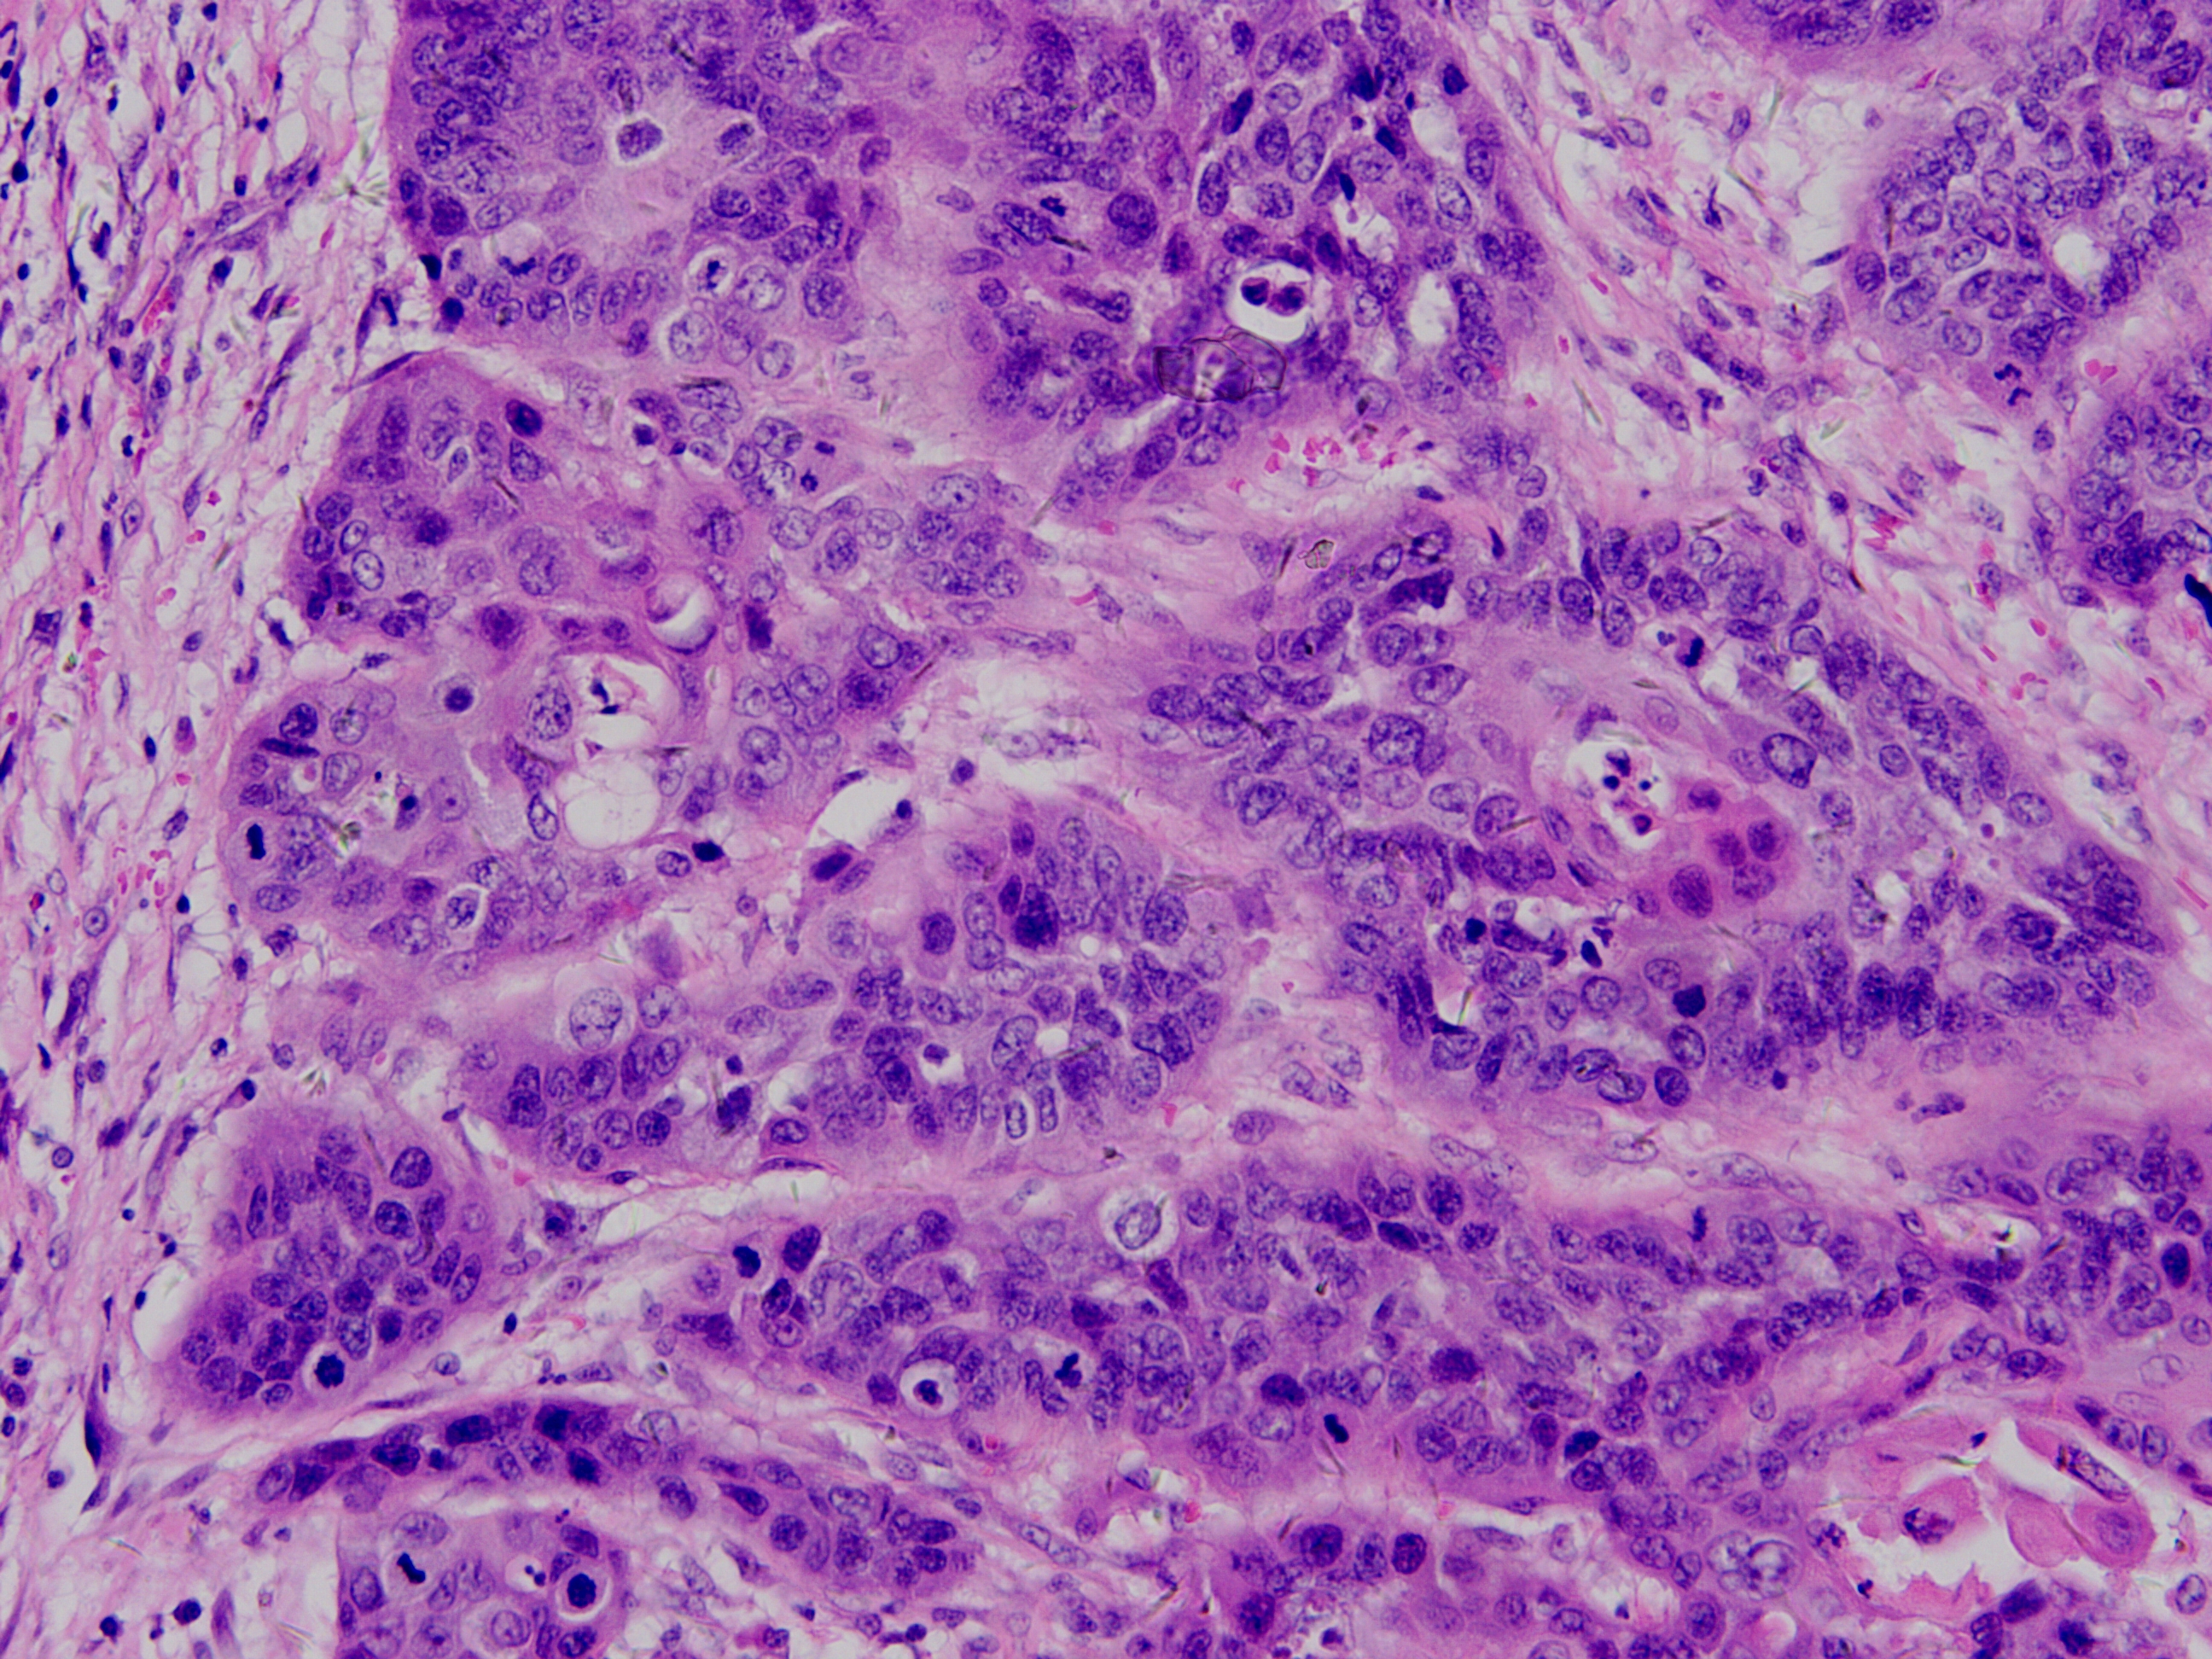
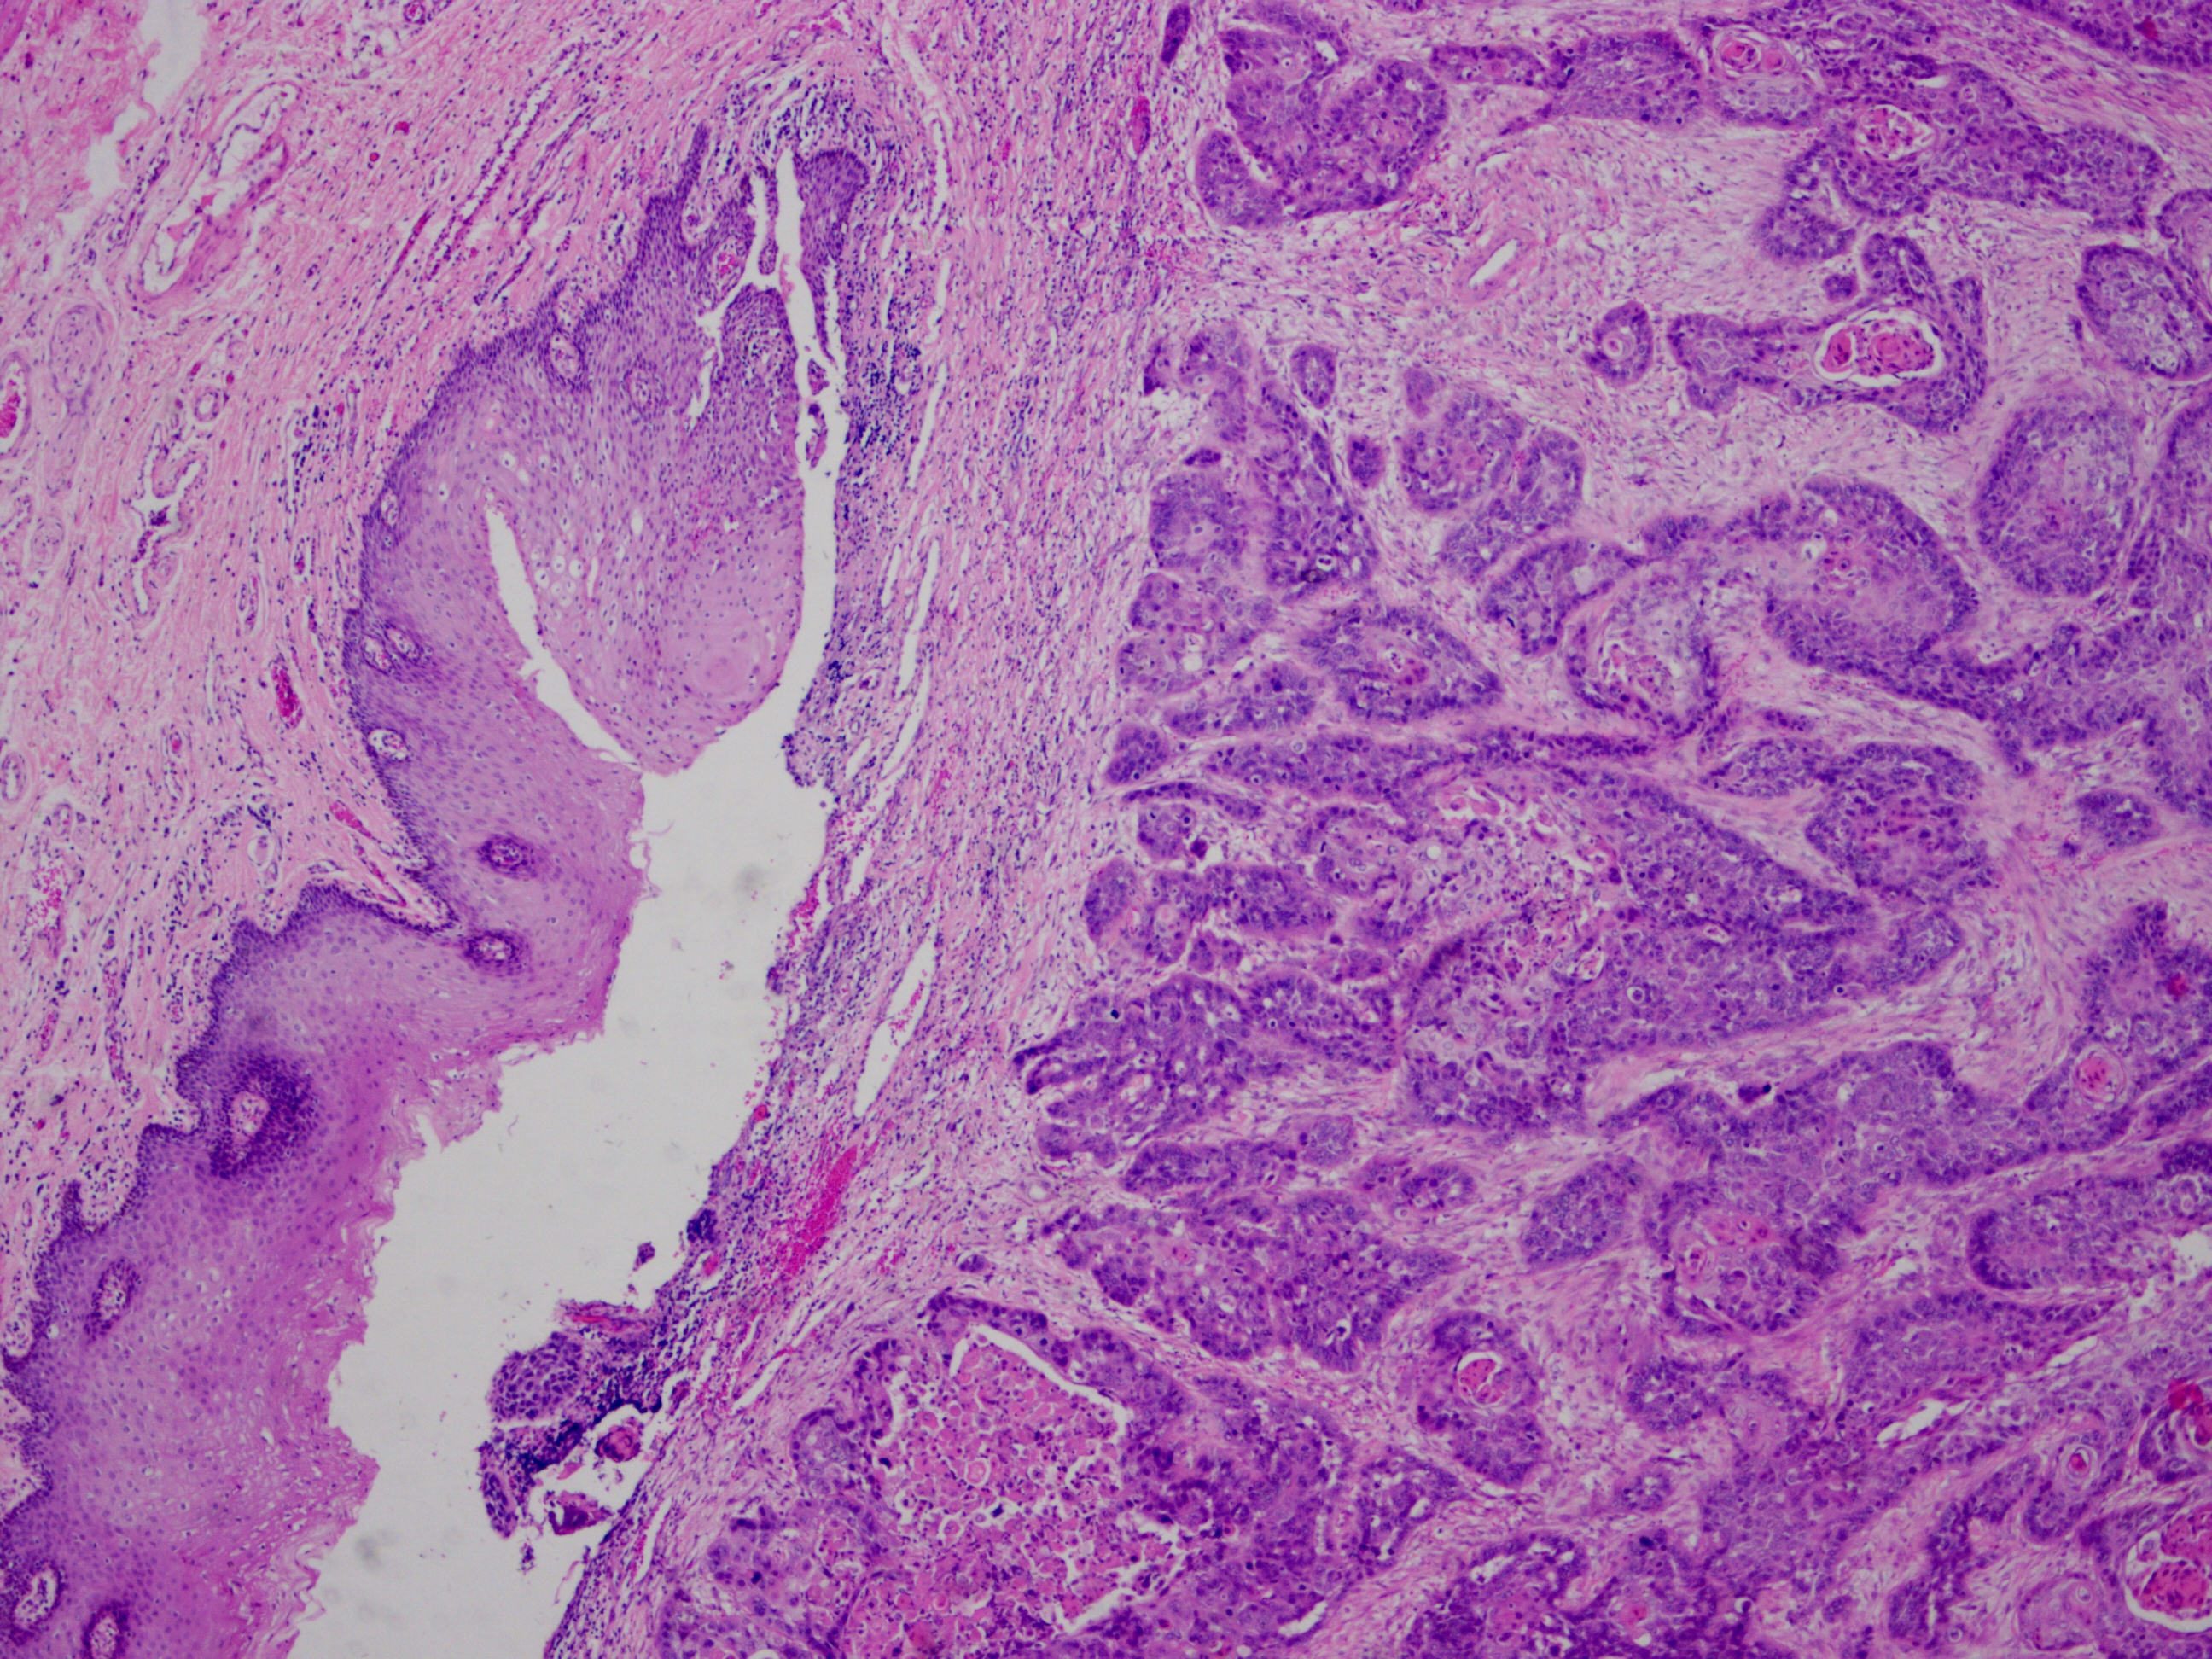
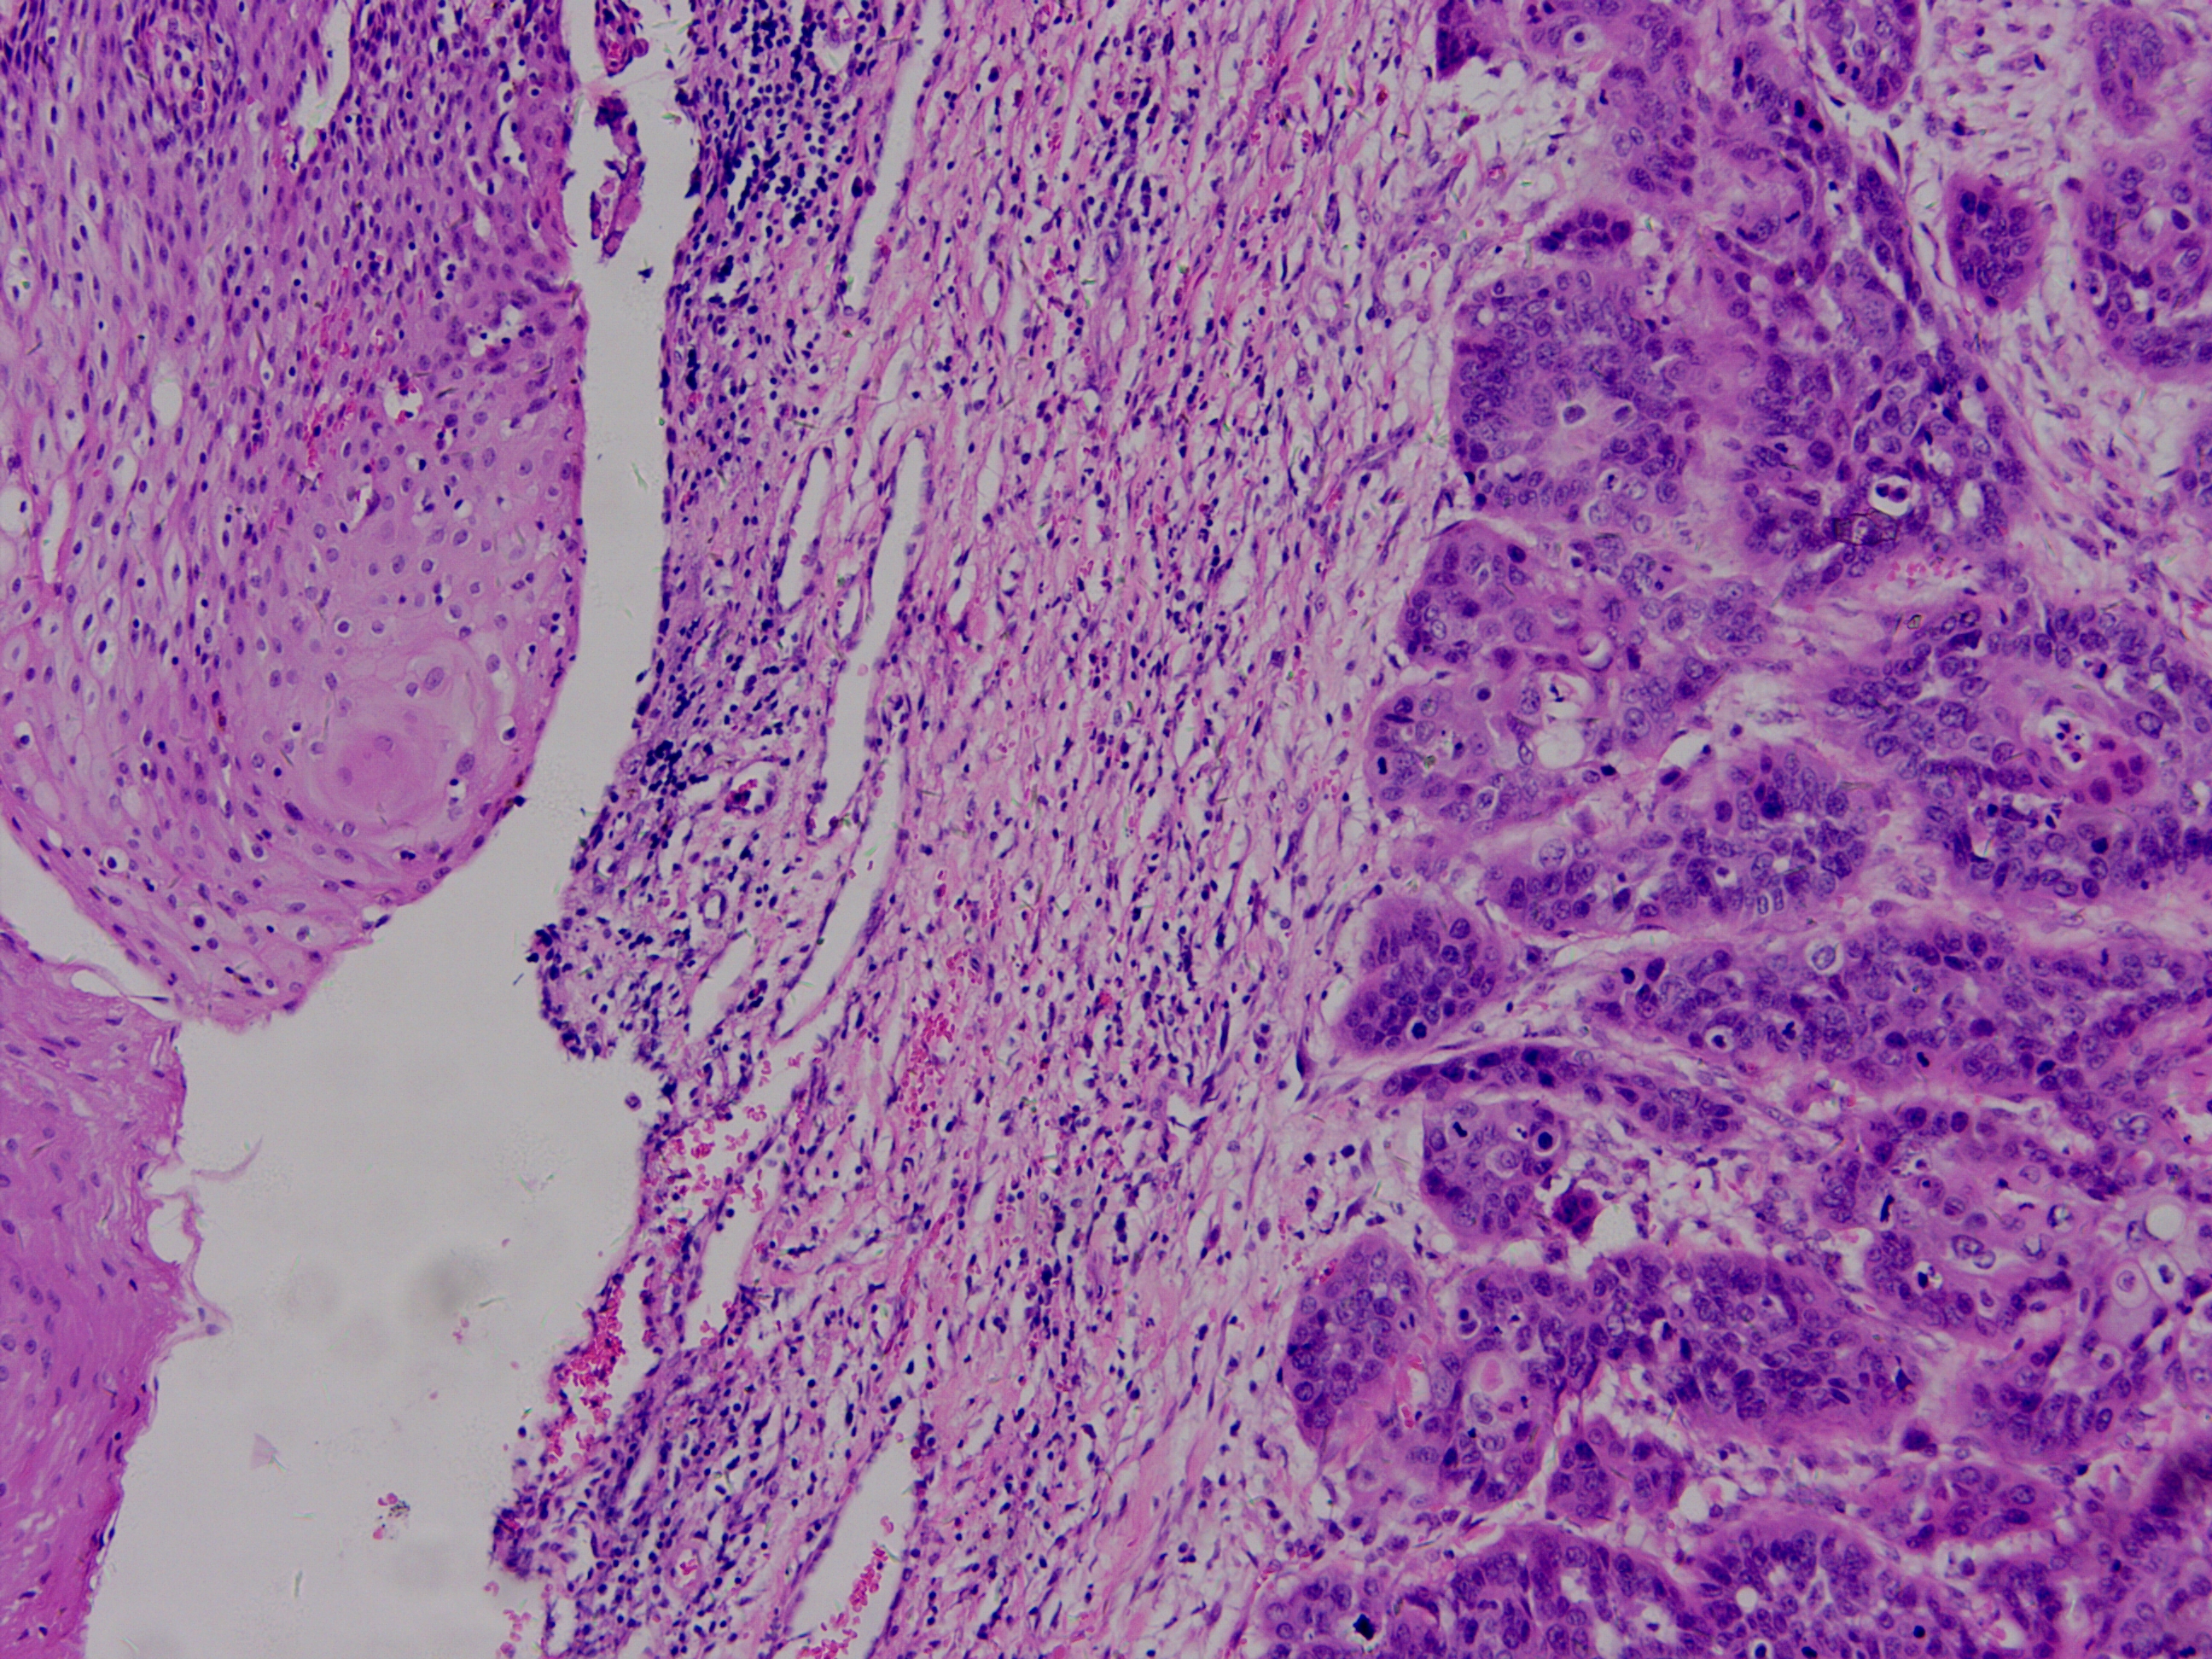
Three microscope photos at ×200, ×40 and ×100, in that order: a lesion removed from the mouth or throat, stained with H&E, showing the lesion.
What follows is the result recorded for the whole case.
{"diagnosis": "squamous cell carcinoma", "differentiation": "moderately differentiated"}